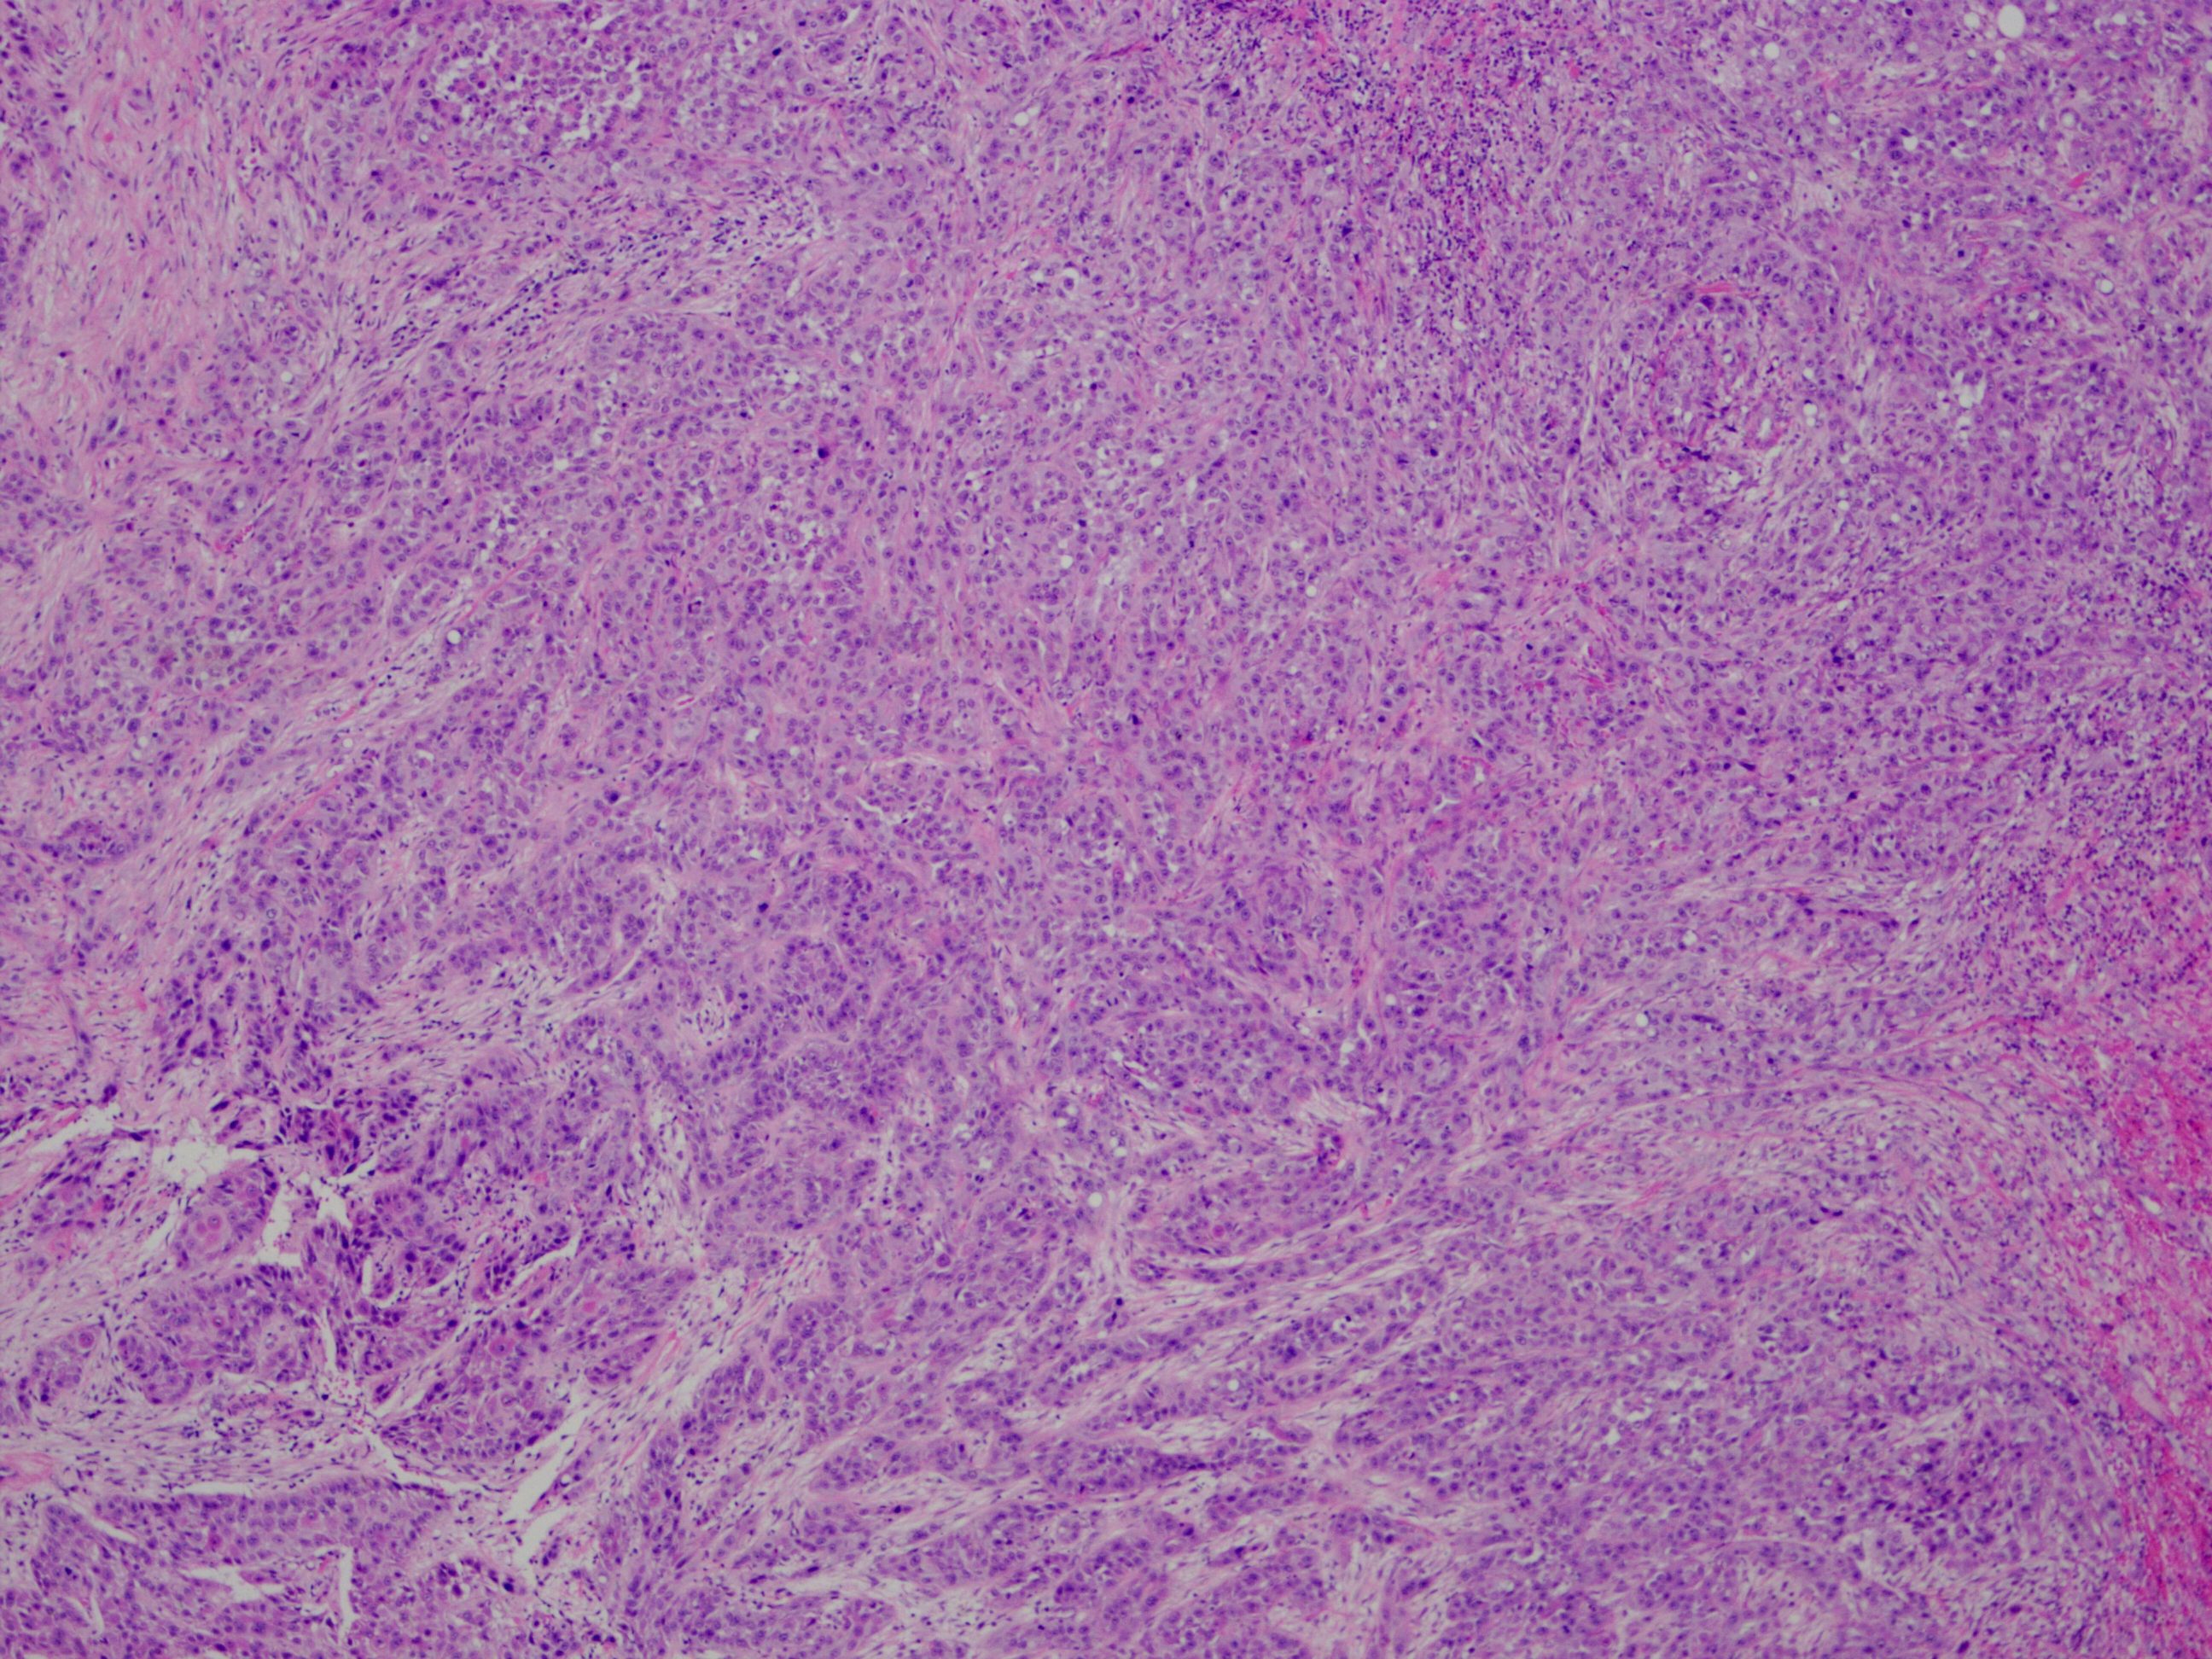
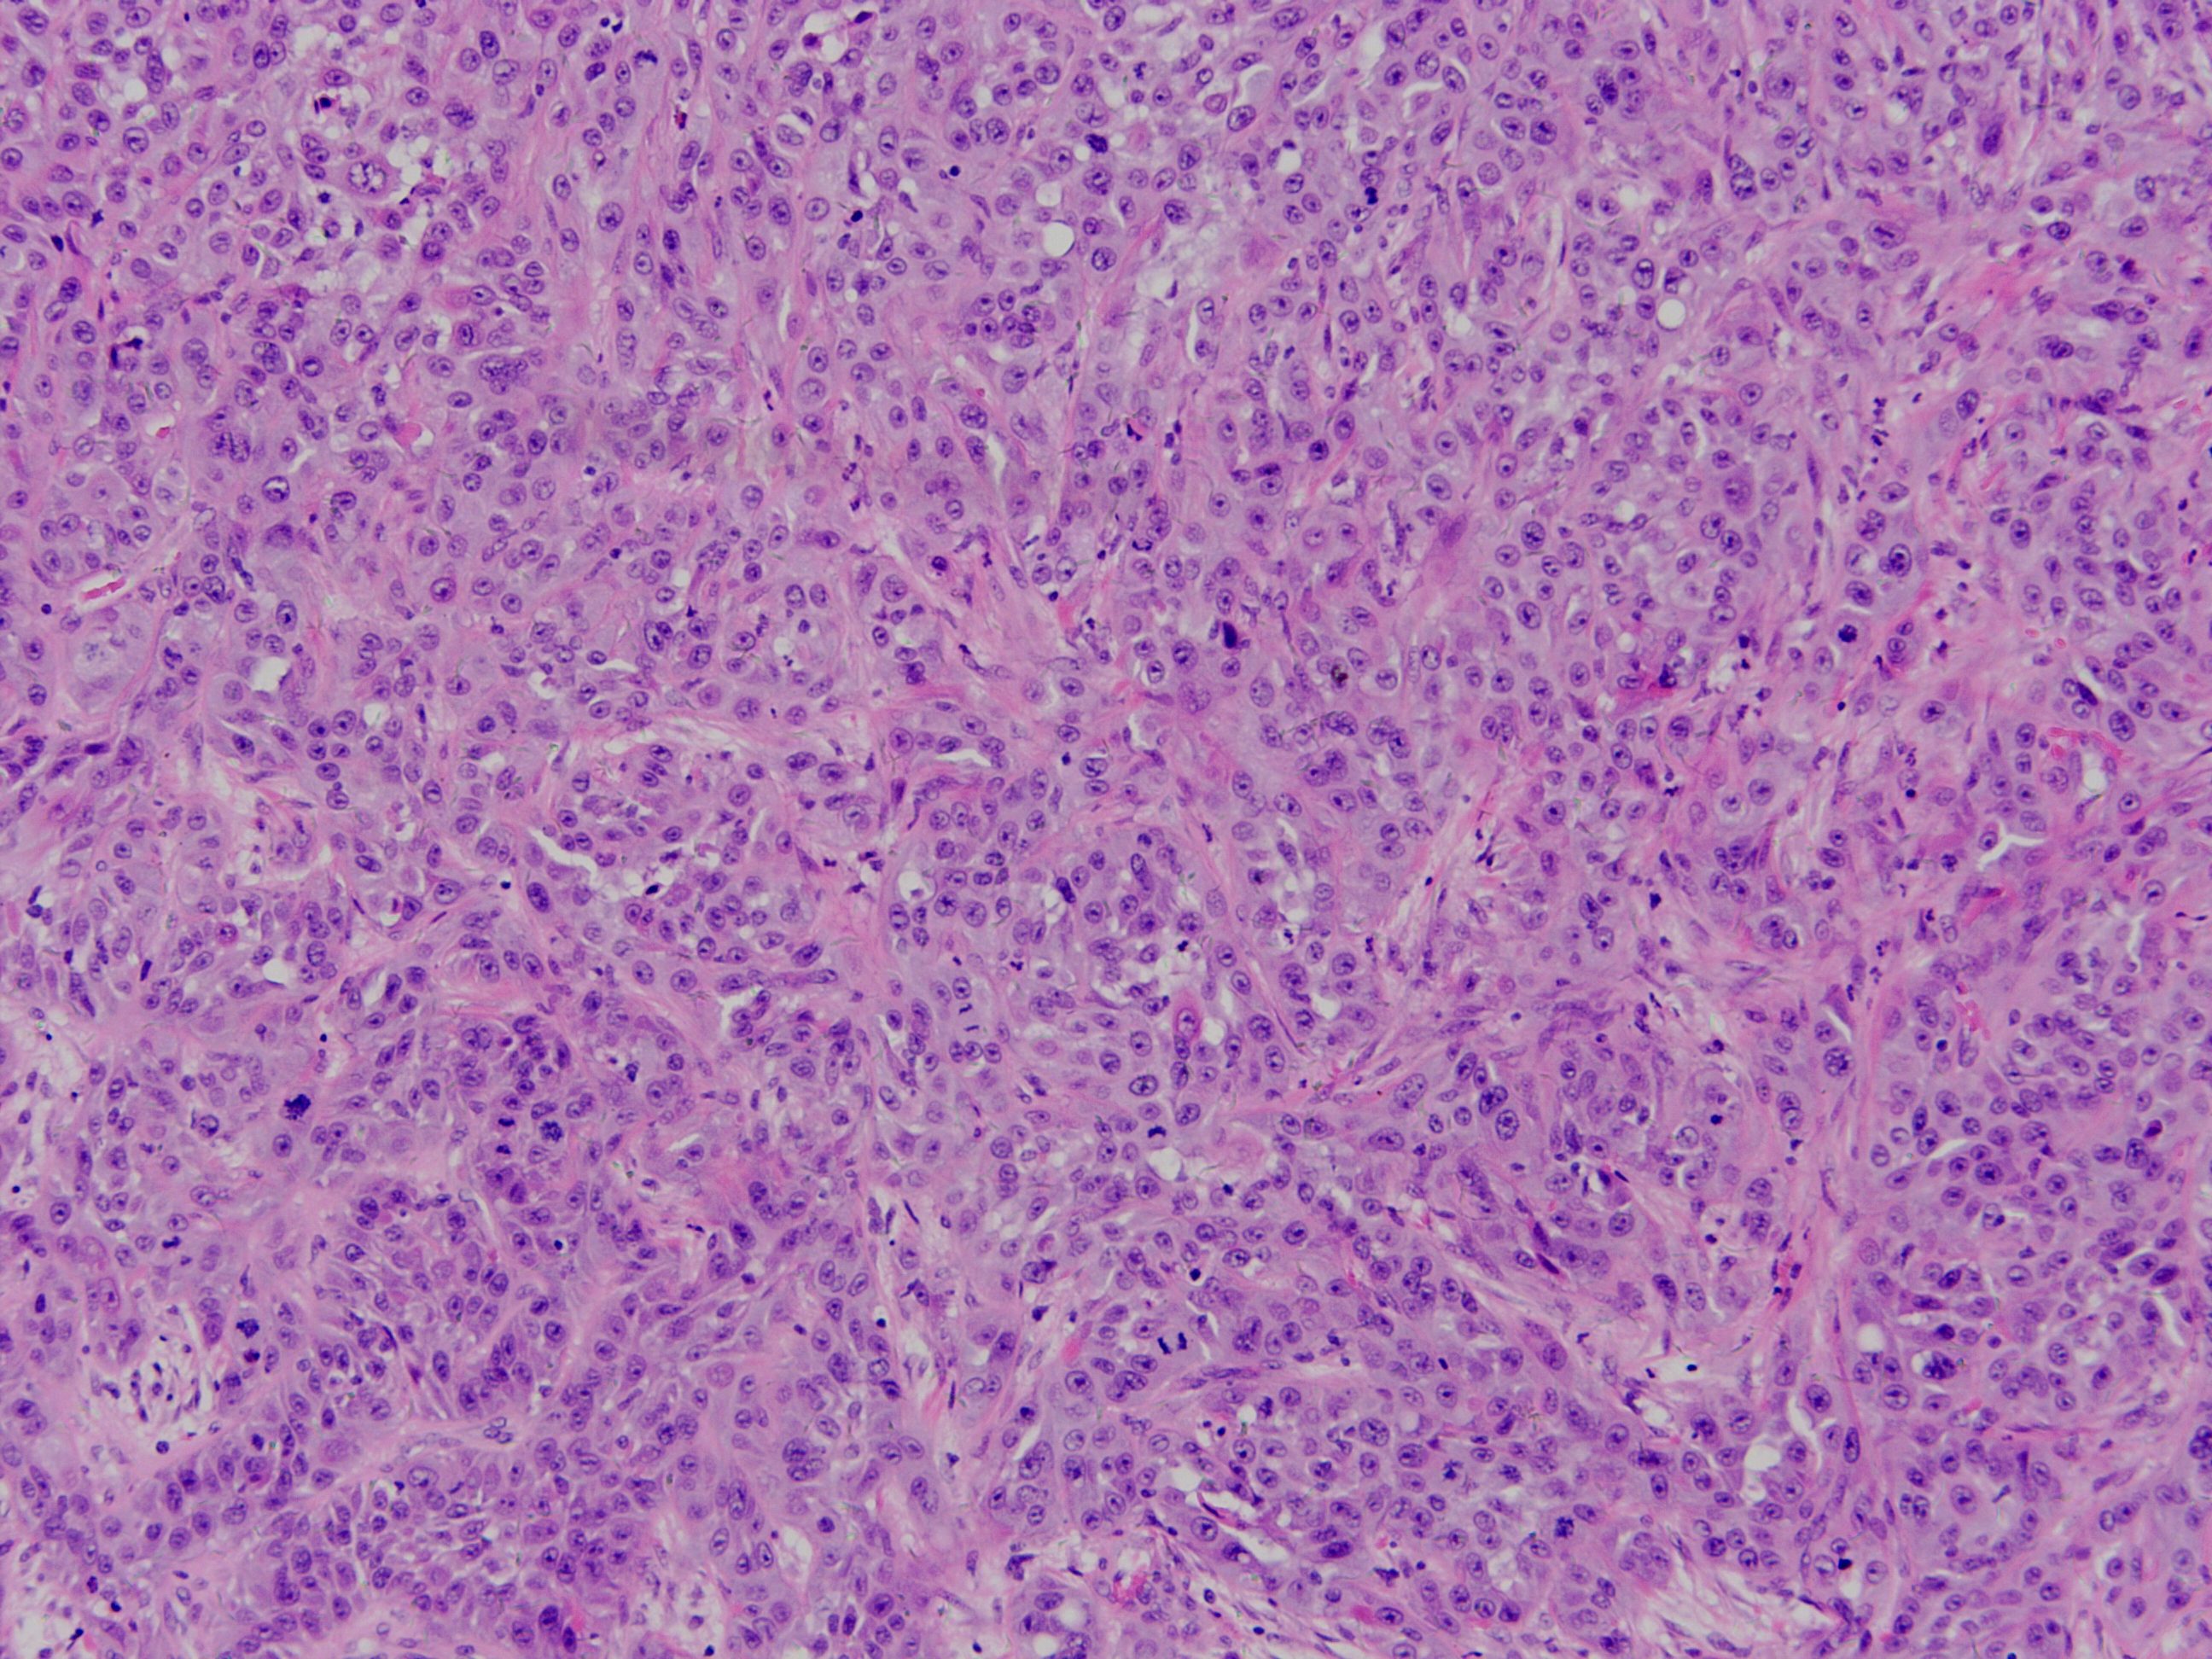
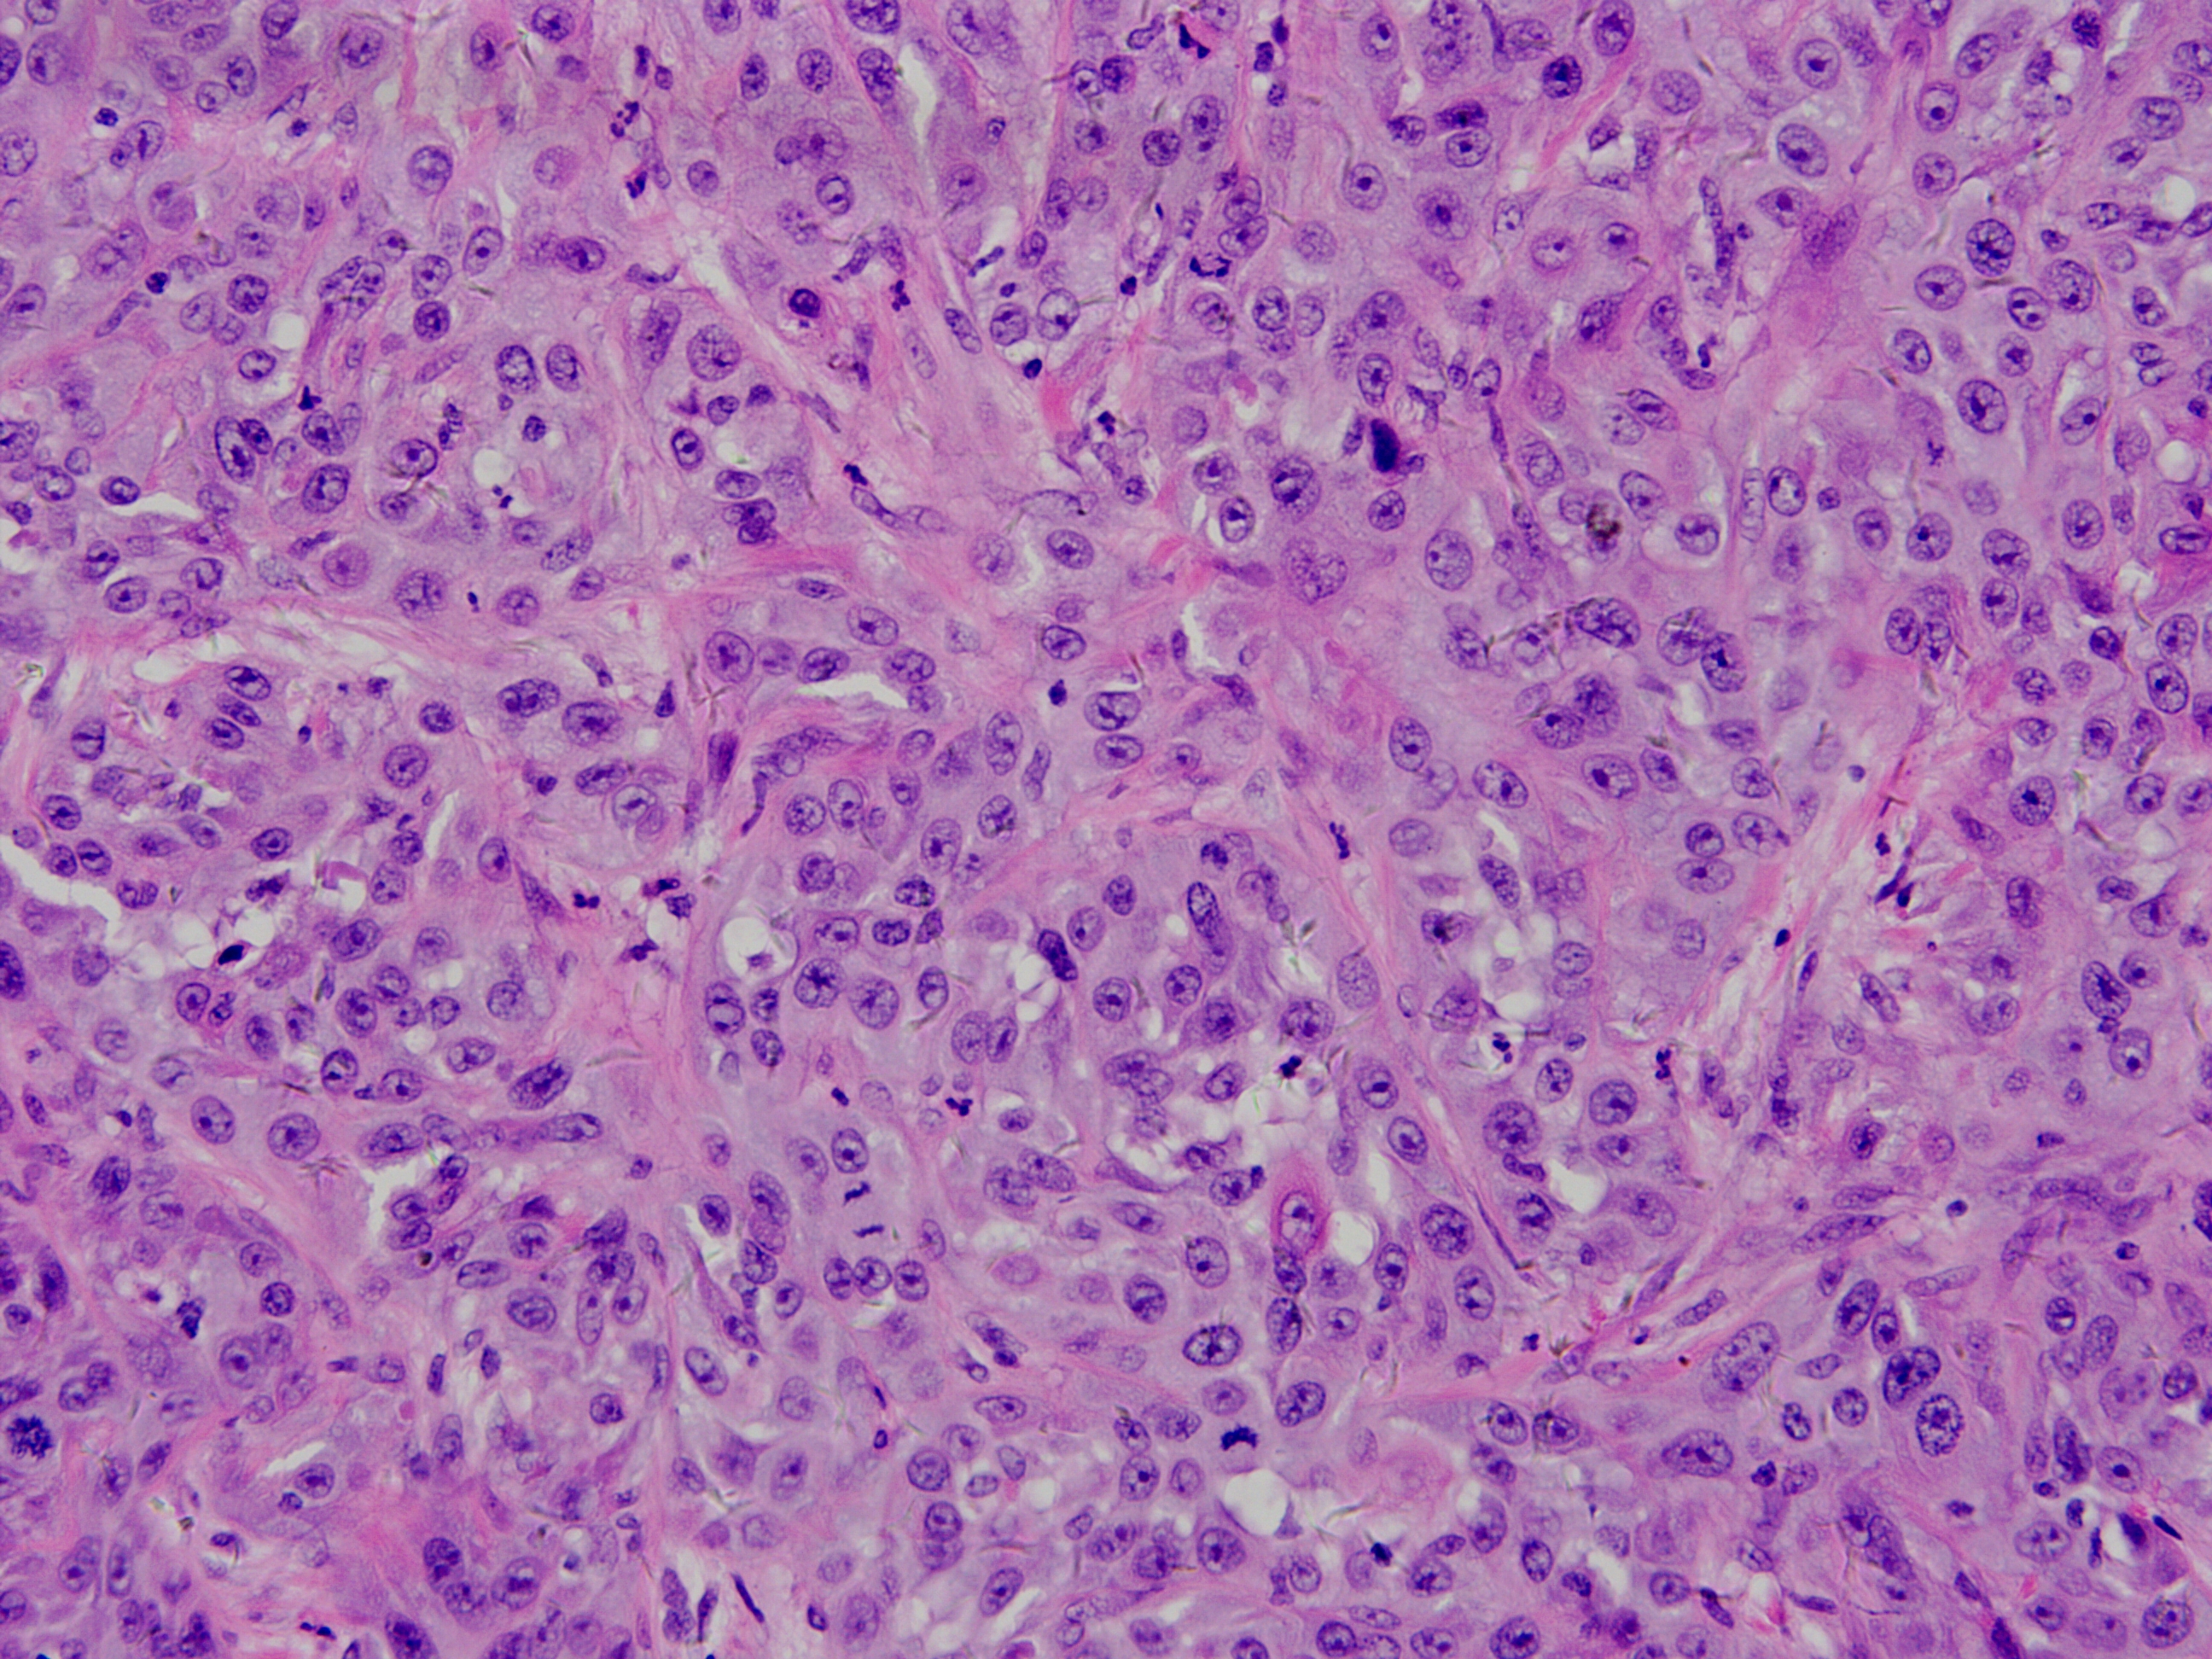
H&E section from the oropharynx or palate showing the central part of the tumor with objectives of 4×, 10× and 20×, in that order.
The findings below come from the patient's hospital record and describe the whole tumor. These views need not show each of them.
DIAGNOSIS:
Poorly differentiated squamous cell carcinoma (G3).
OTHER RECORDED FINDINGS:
The record notes perineural invasion (PNI) and vascular invasion. The surgical margin was negative.